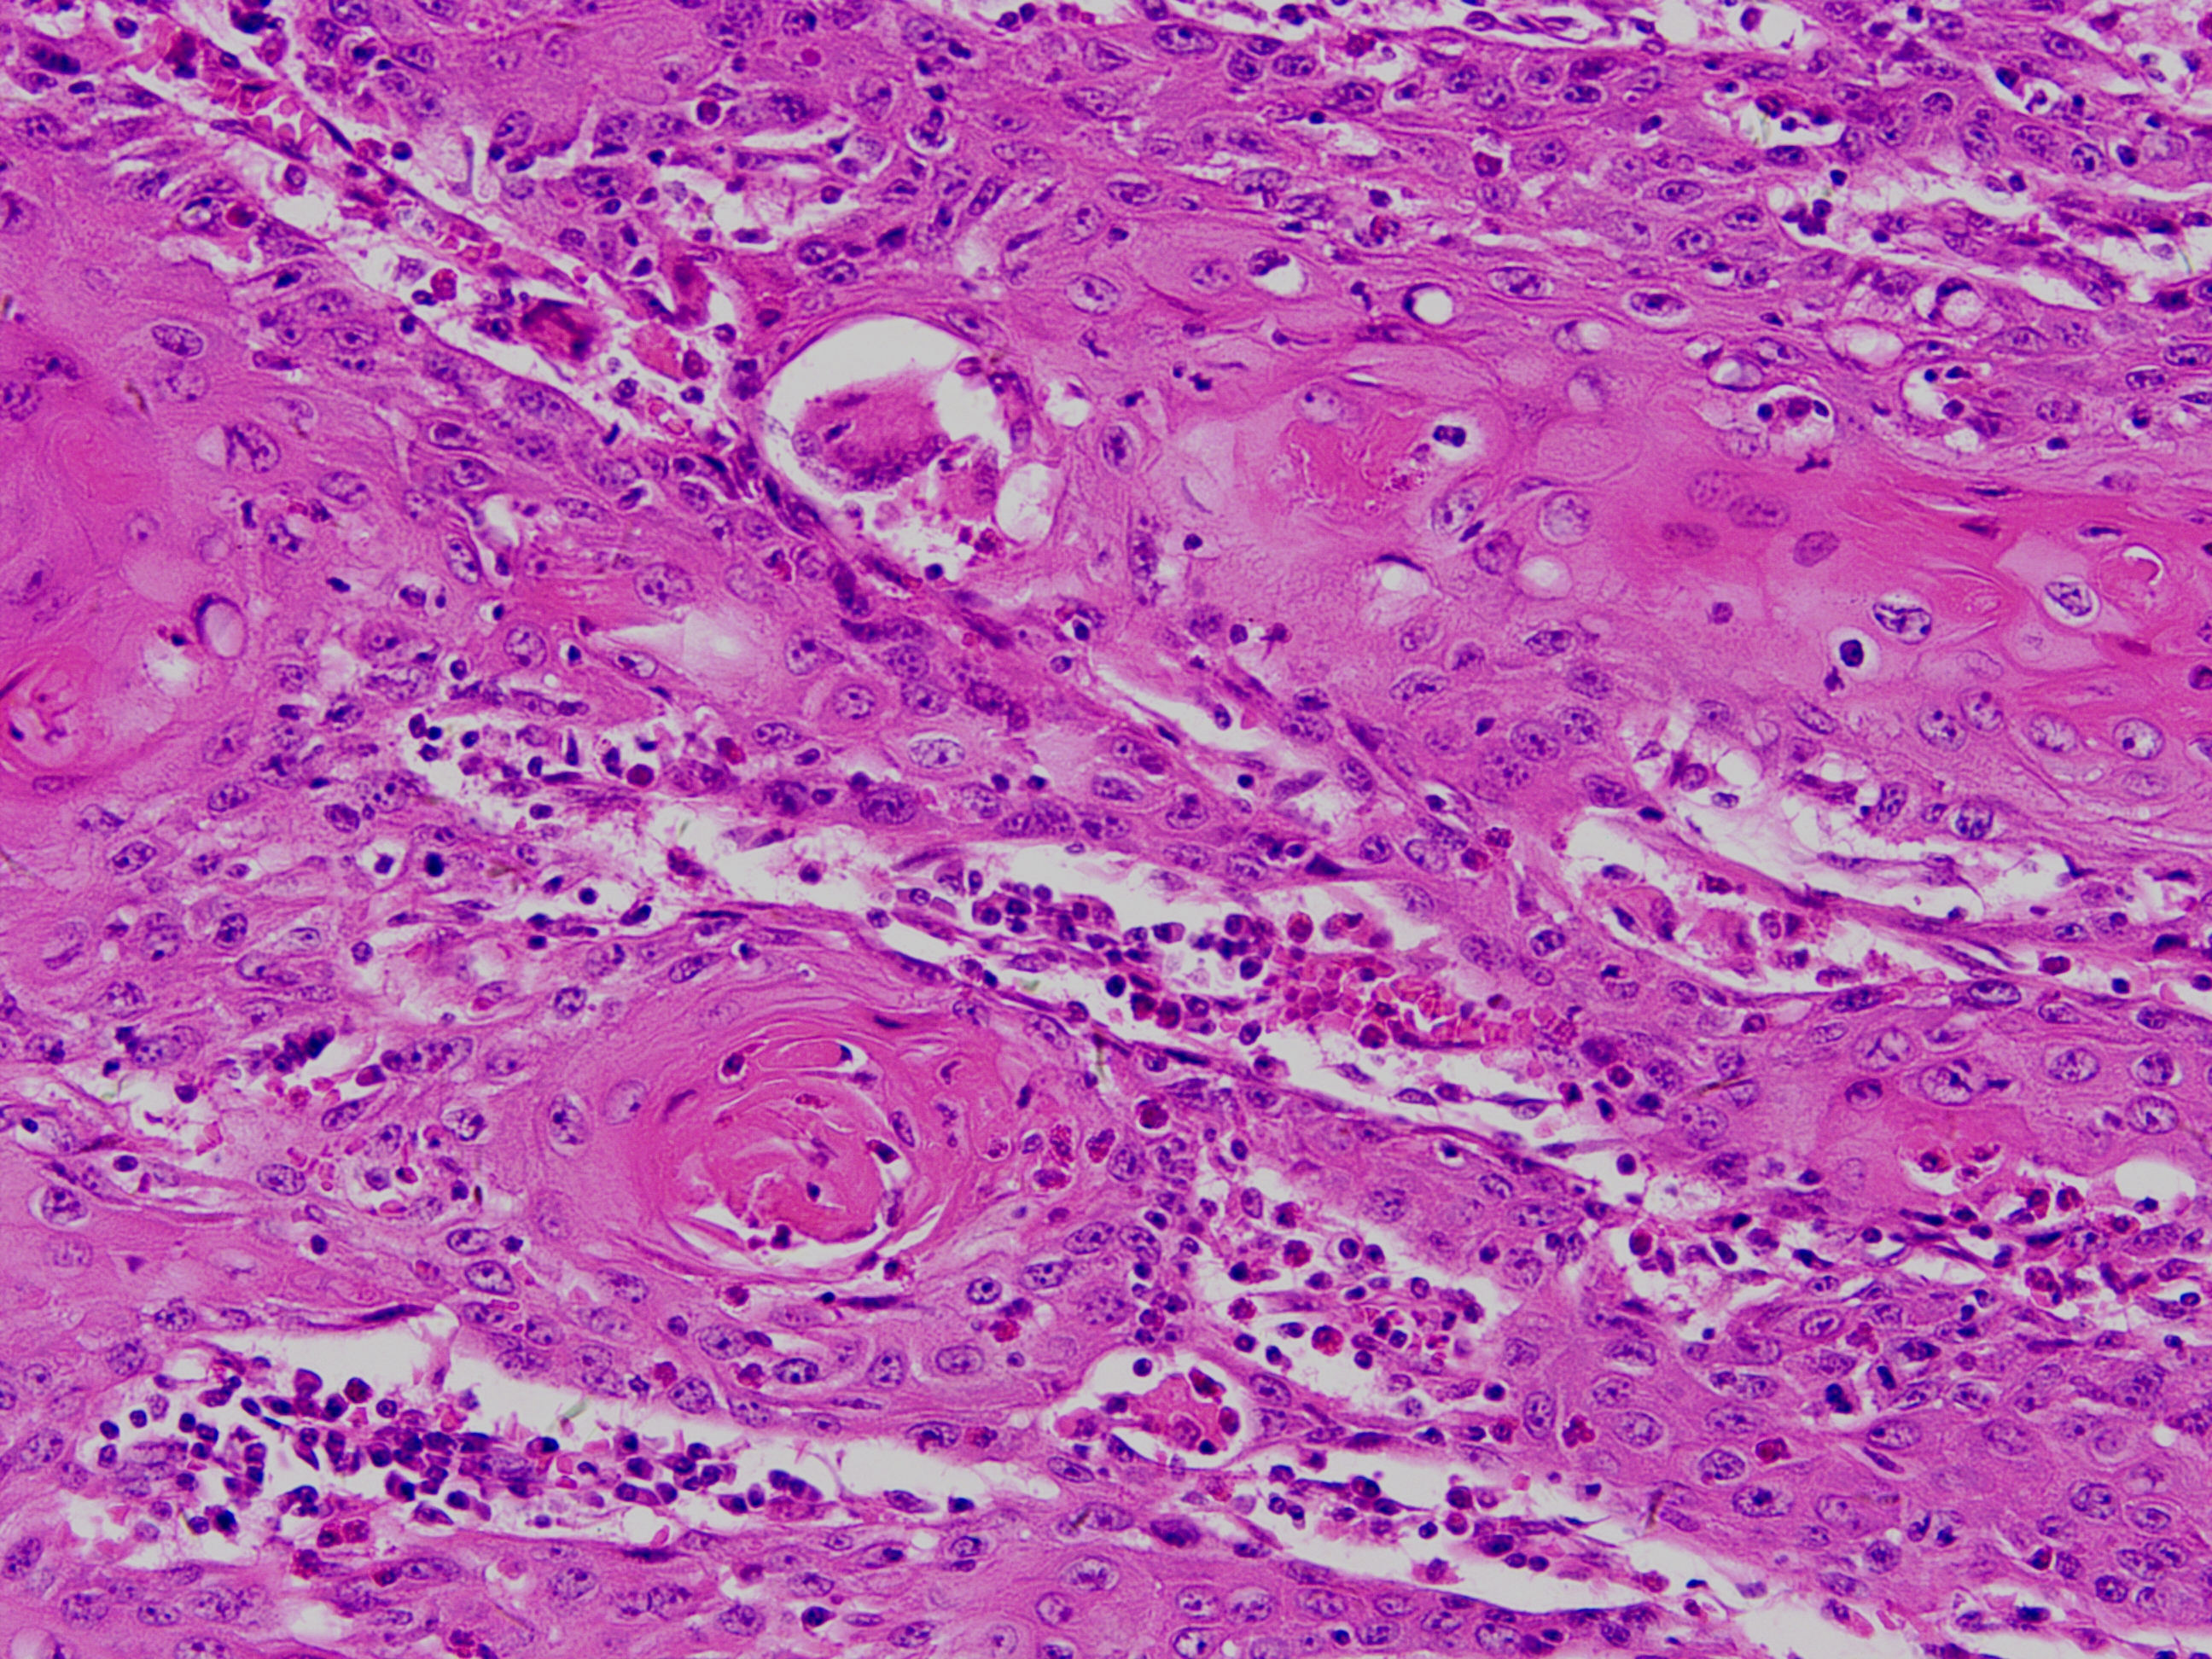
(H&E, original magnification x200)
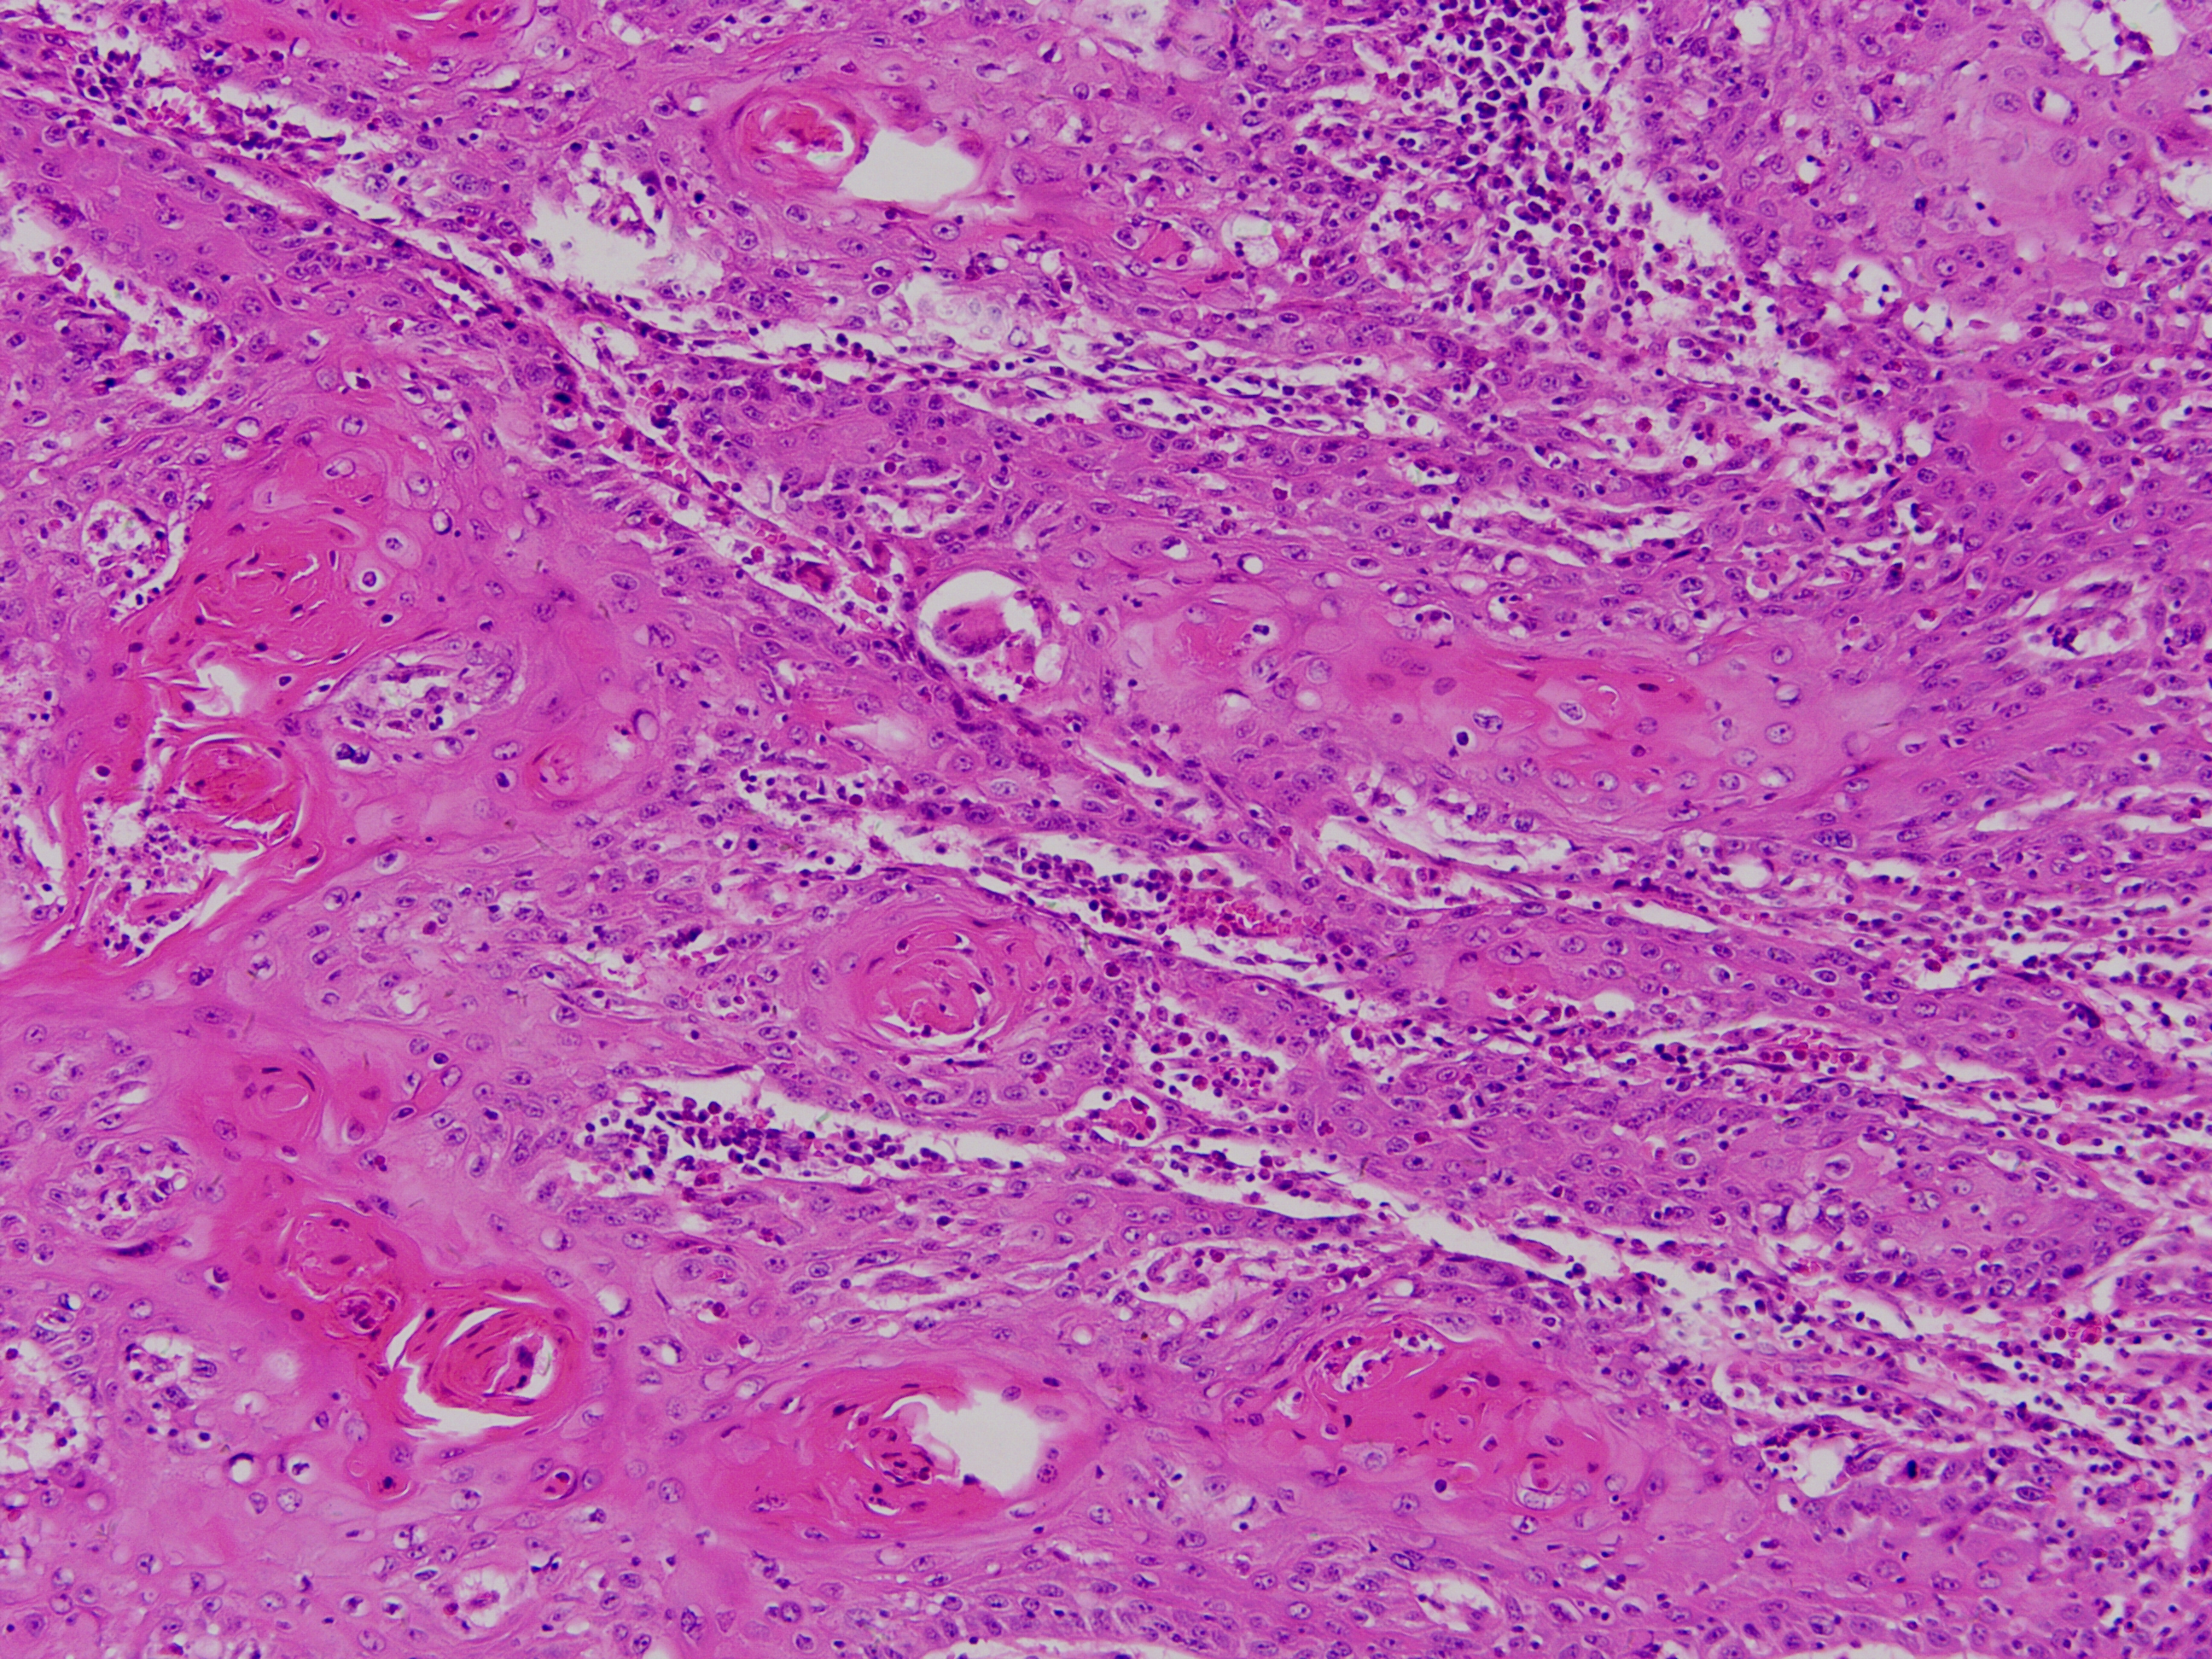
(H&E, original magnification x100)
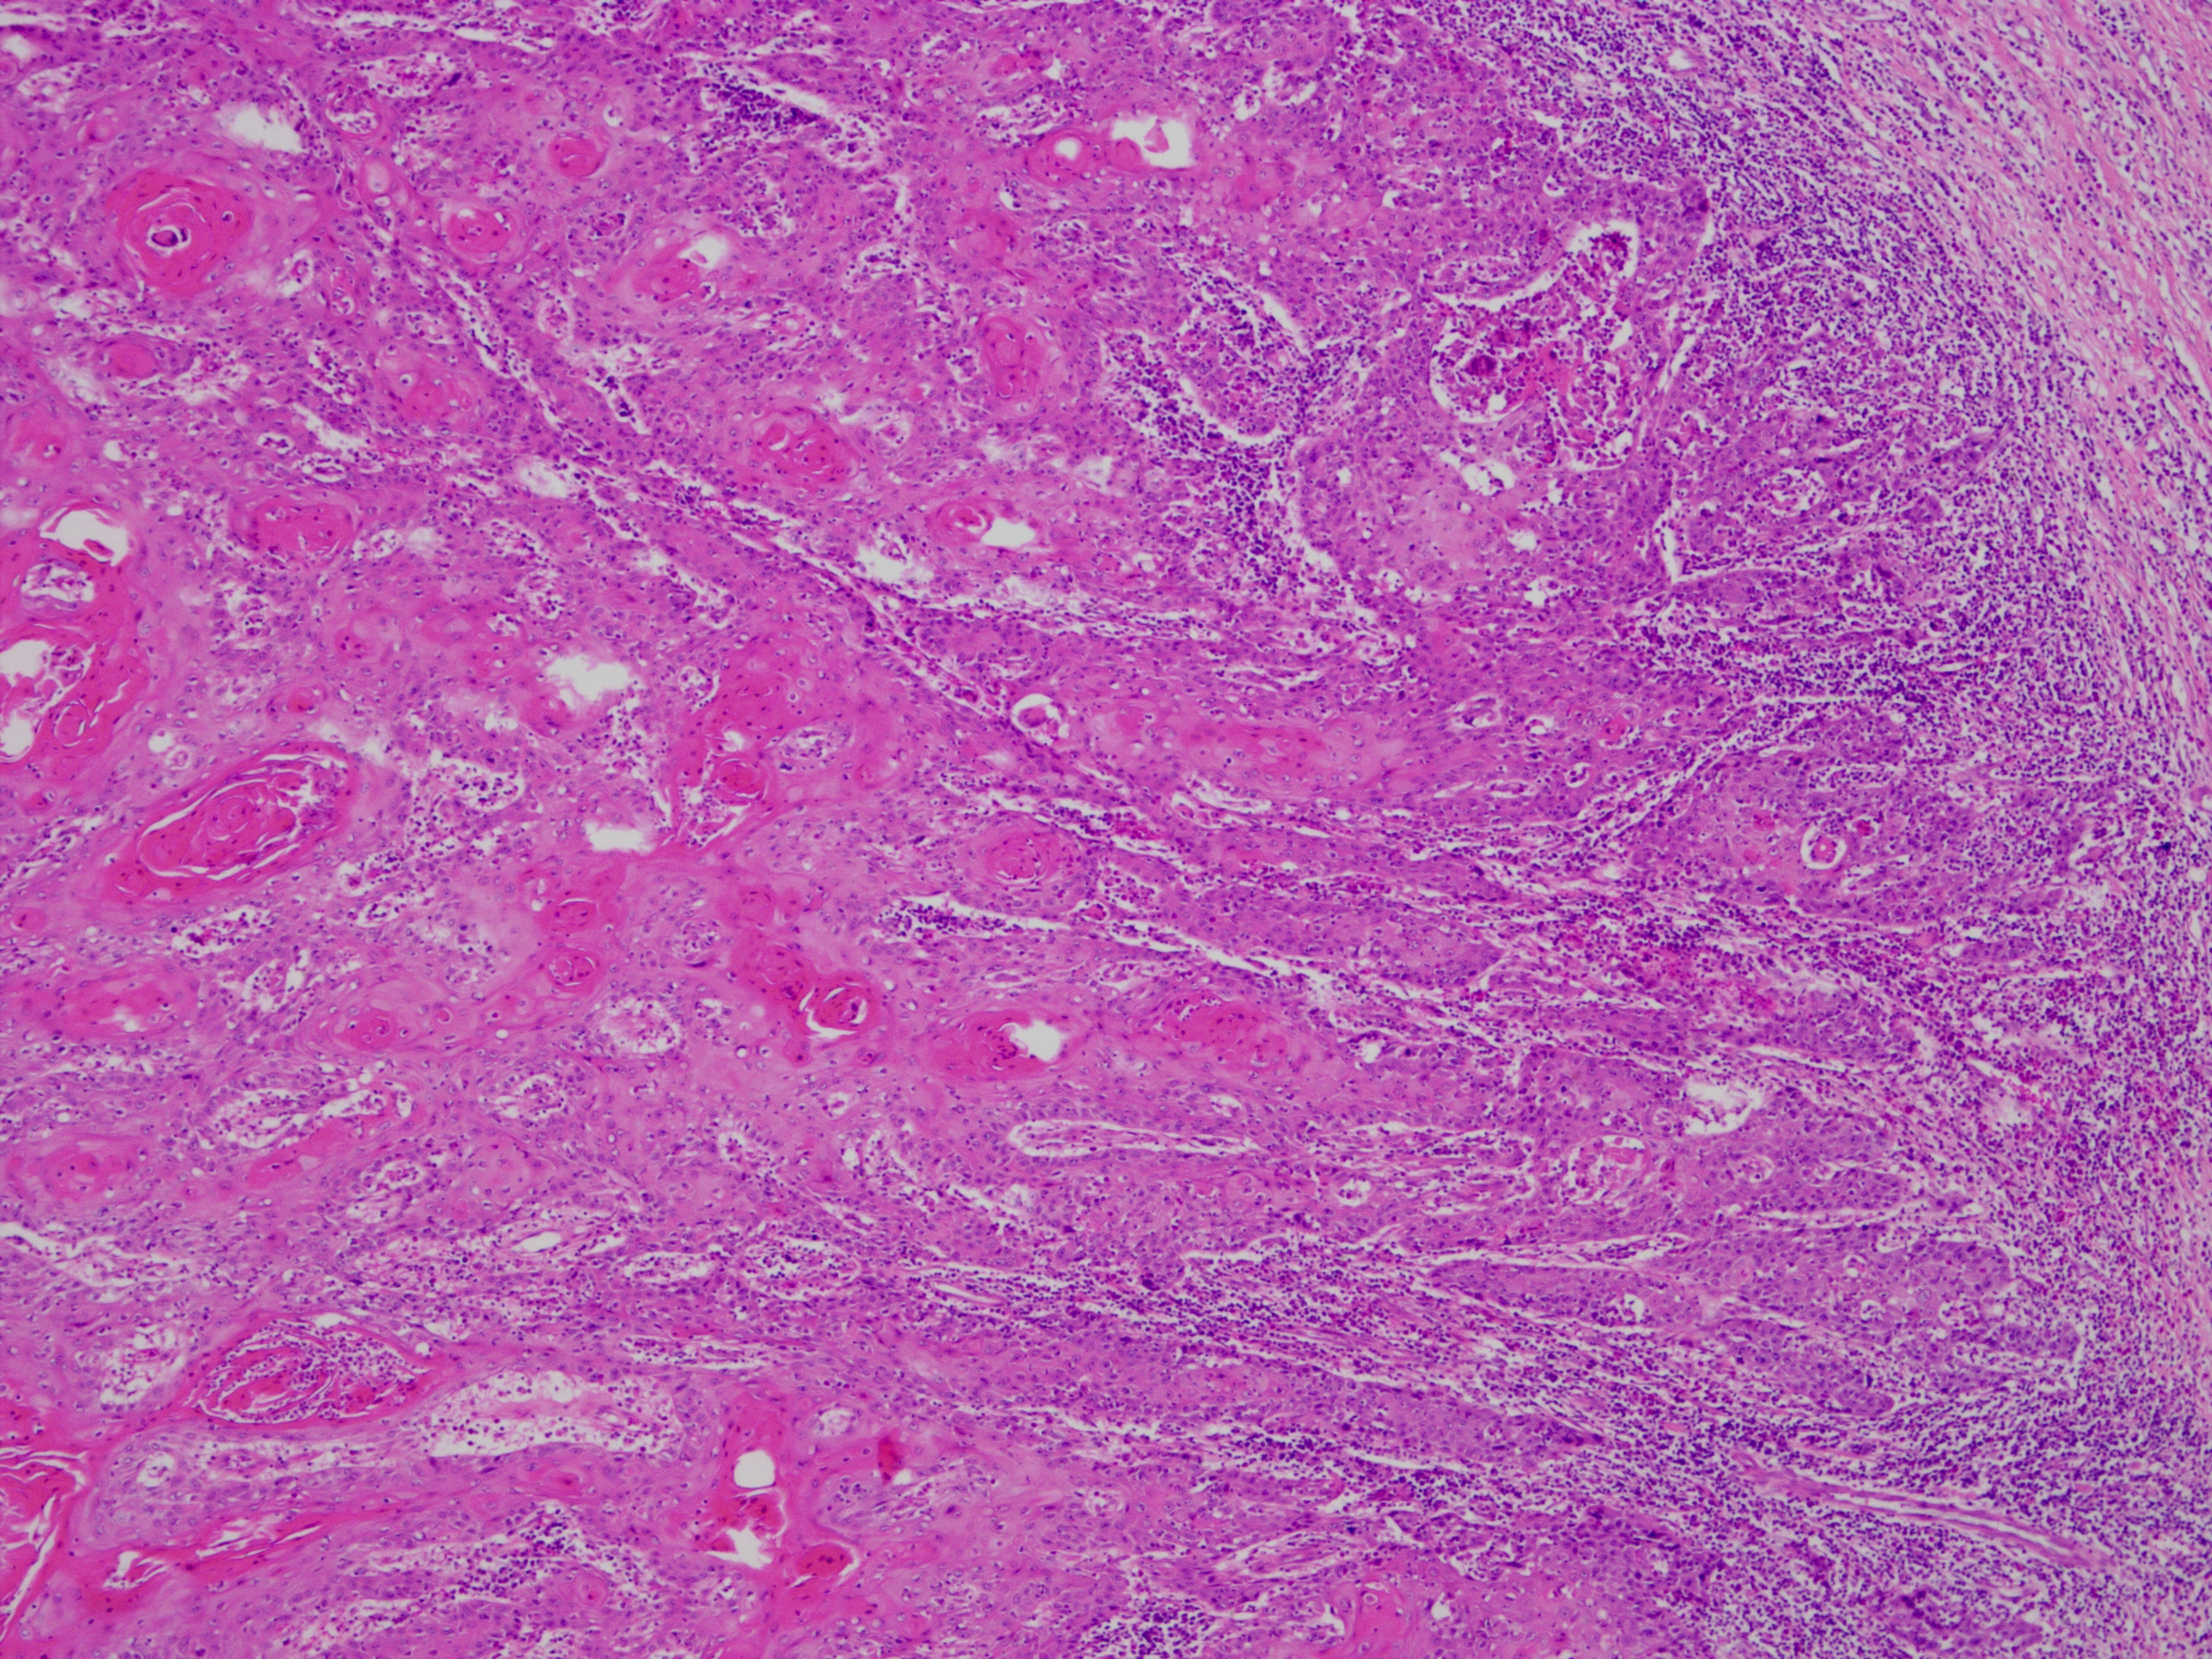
(H&E, original magnification x40)
Light microscopy, hematoxylin and eosin stain, tissue from the floor of the mouth. In view is the center of the lesion.
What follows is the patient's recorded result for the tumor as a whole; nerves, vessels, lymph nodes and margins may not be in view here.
{"diagnosis": "squamous cell carcinoma", "differentiation": "moderately differentiated", "recorded_in_chart": {"vascular_invasion": false, "perineural_invasion": false, "lymph_node_metastasis": false, "surgical_margin": "clear of tumor"}}